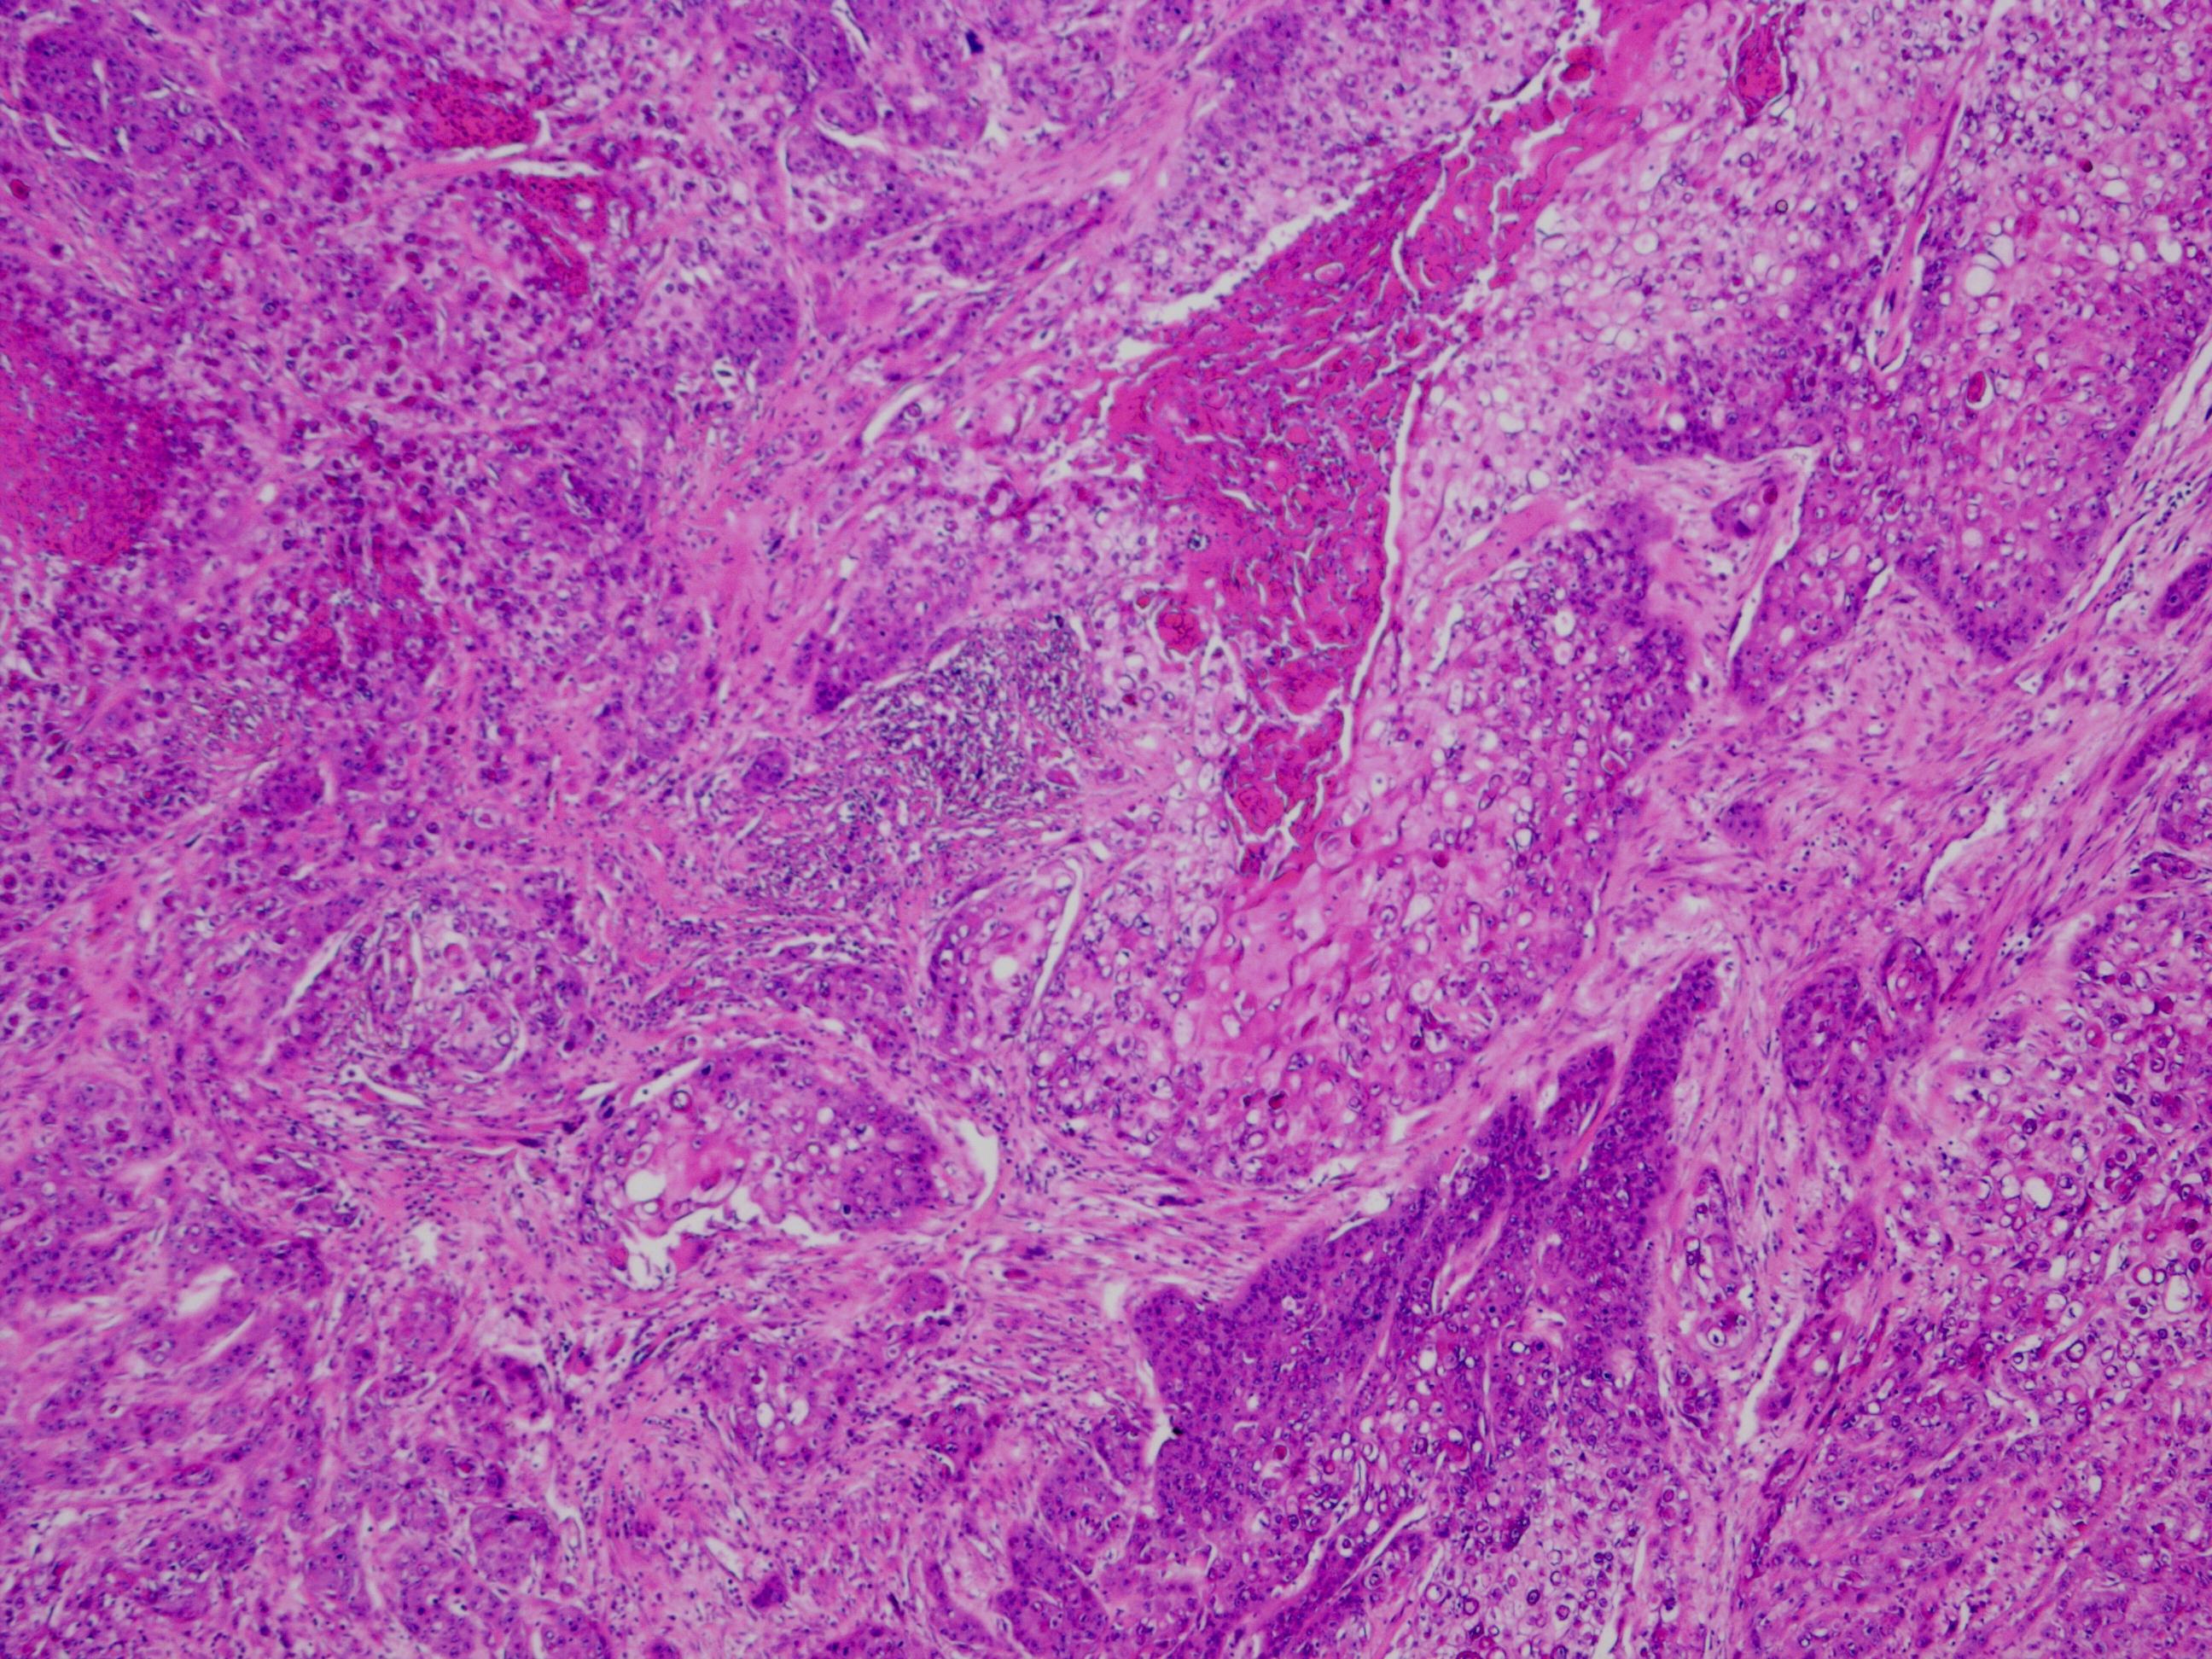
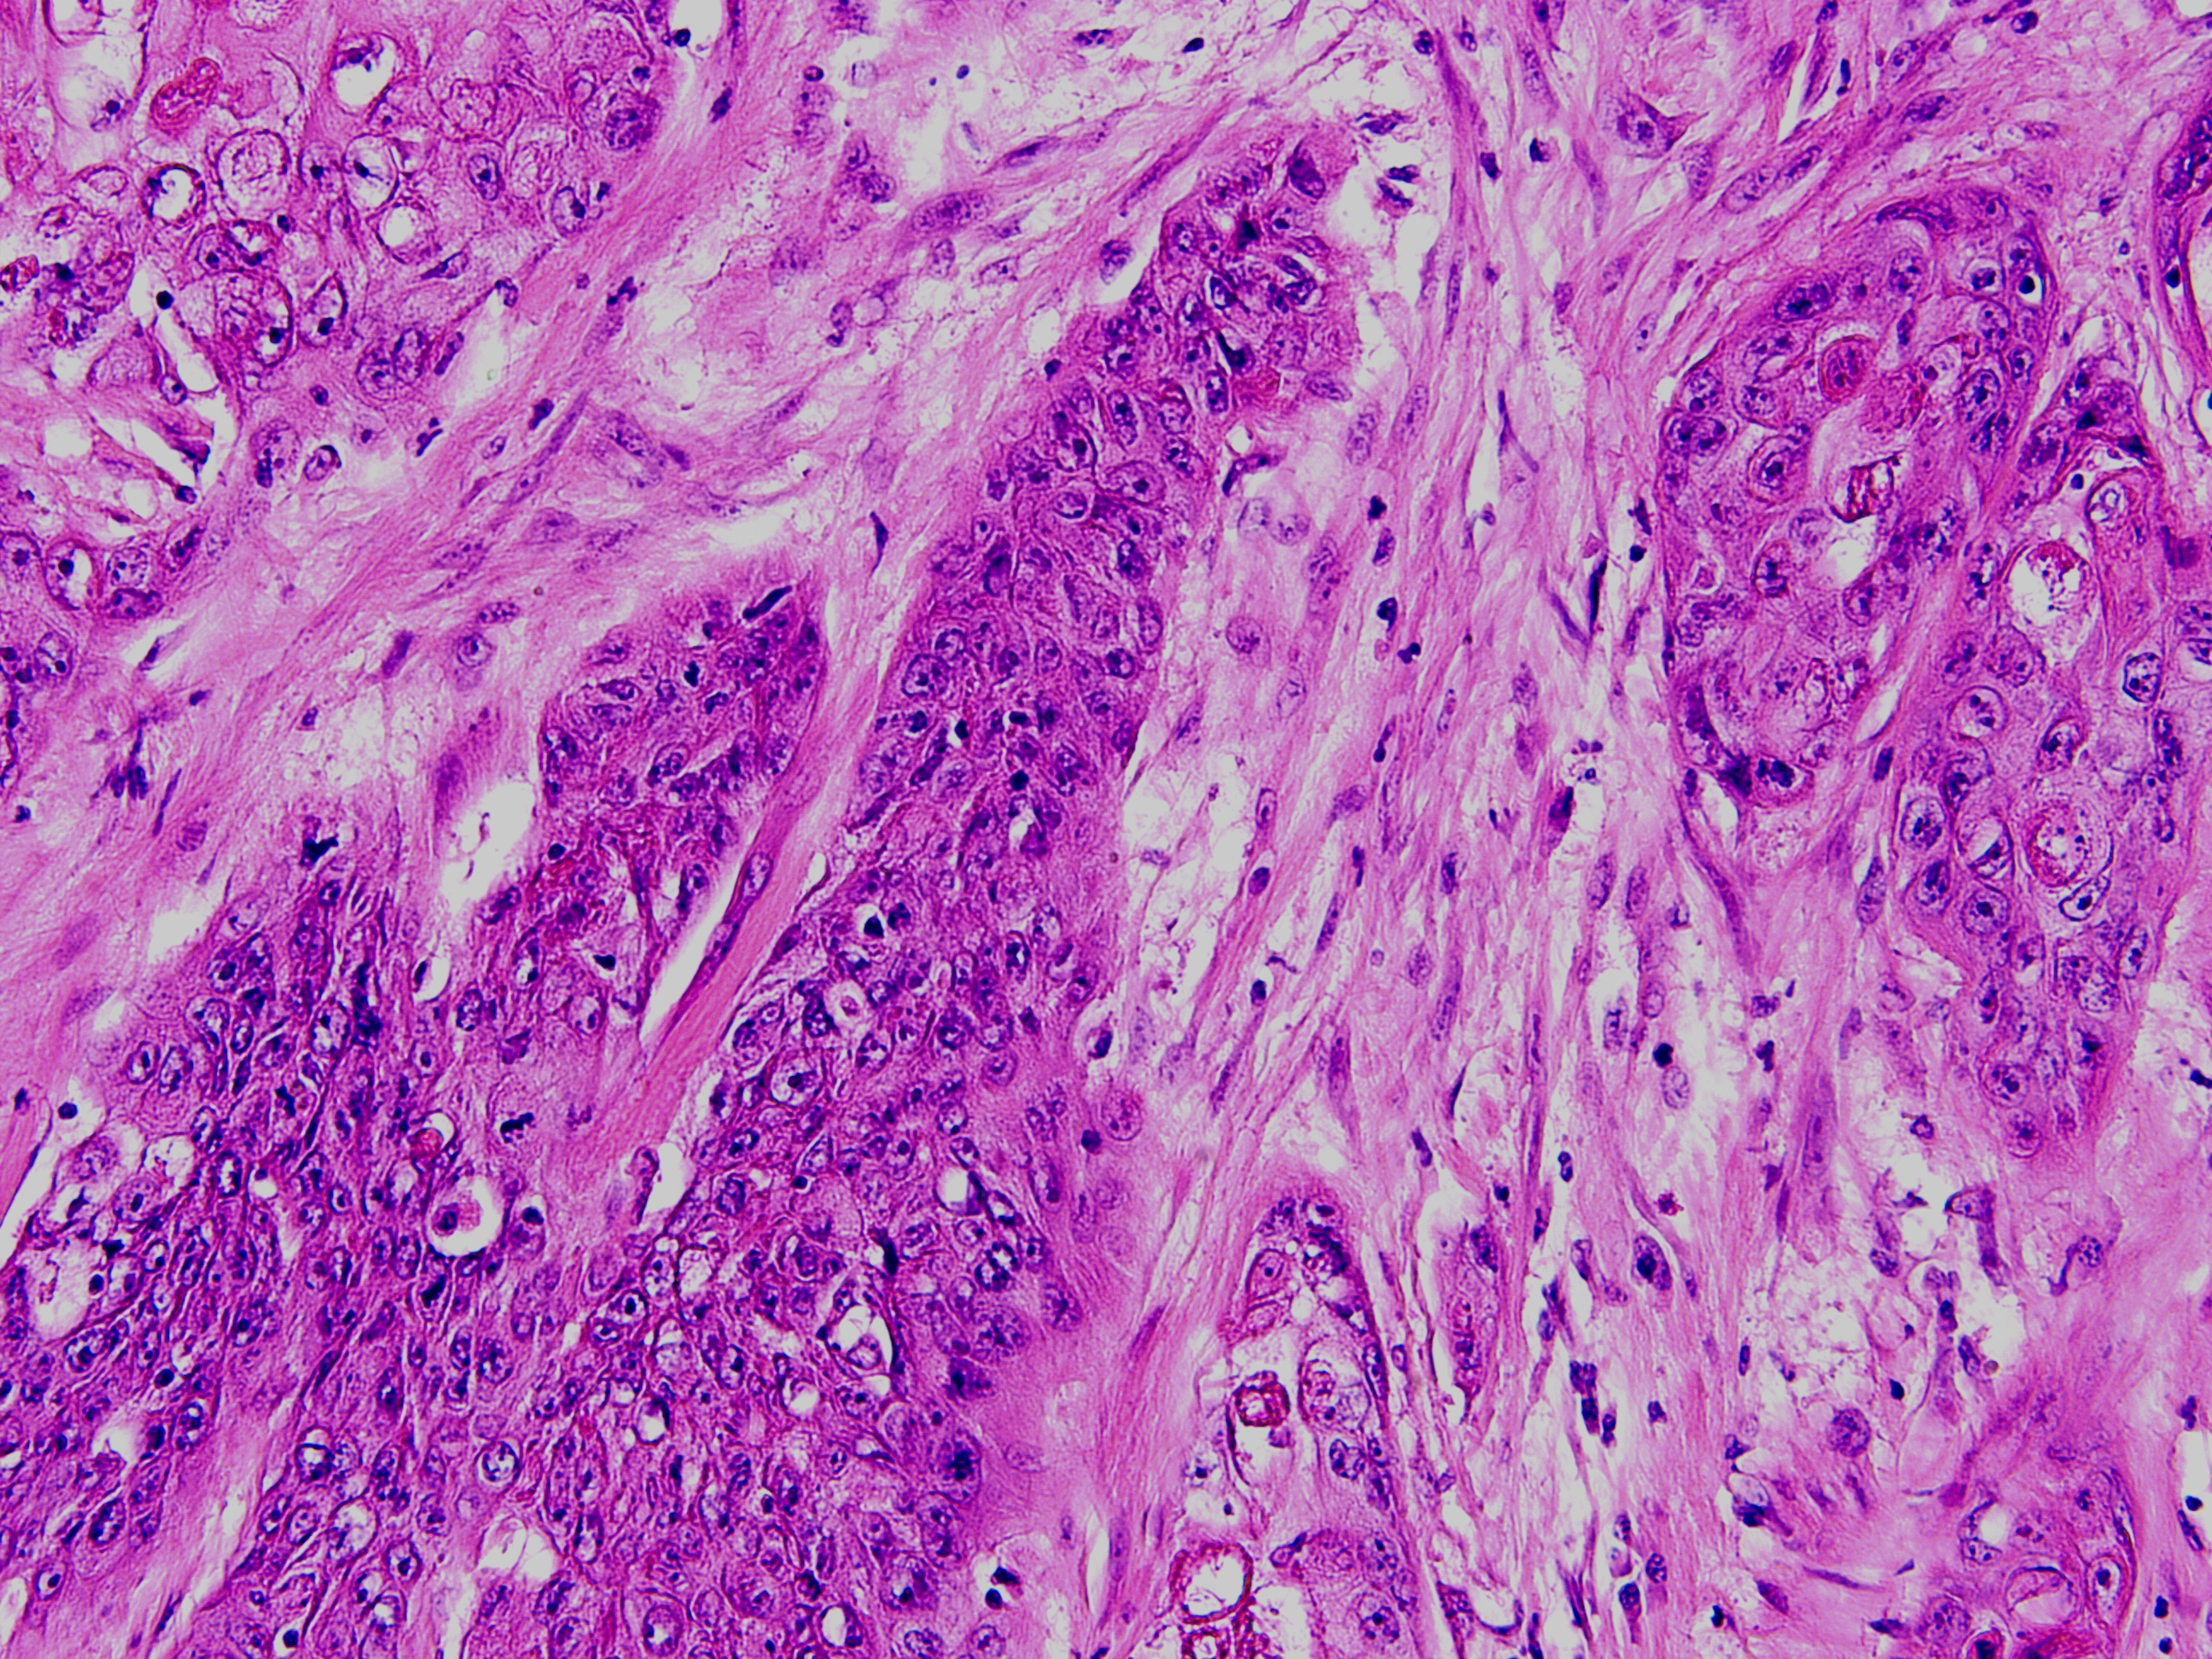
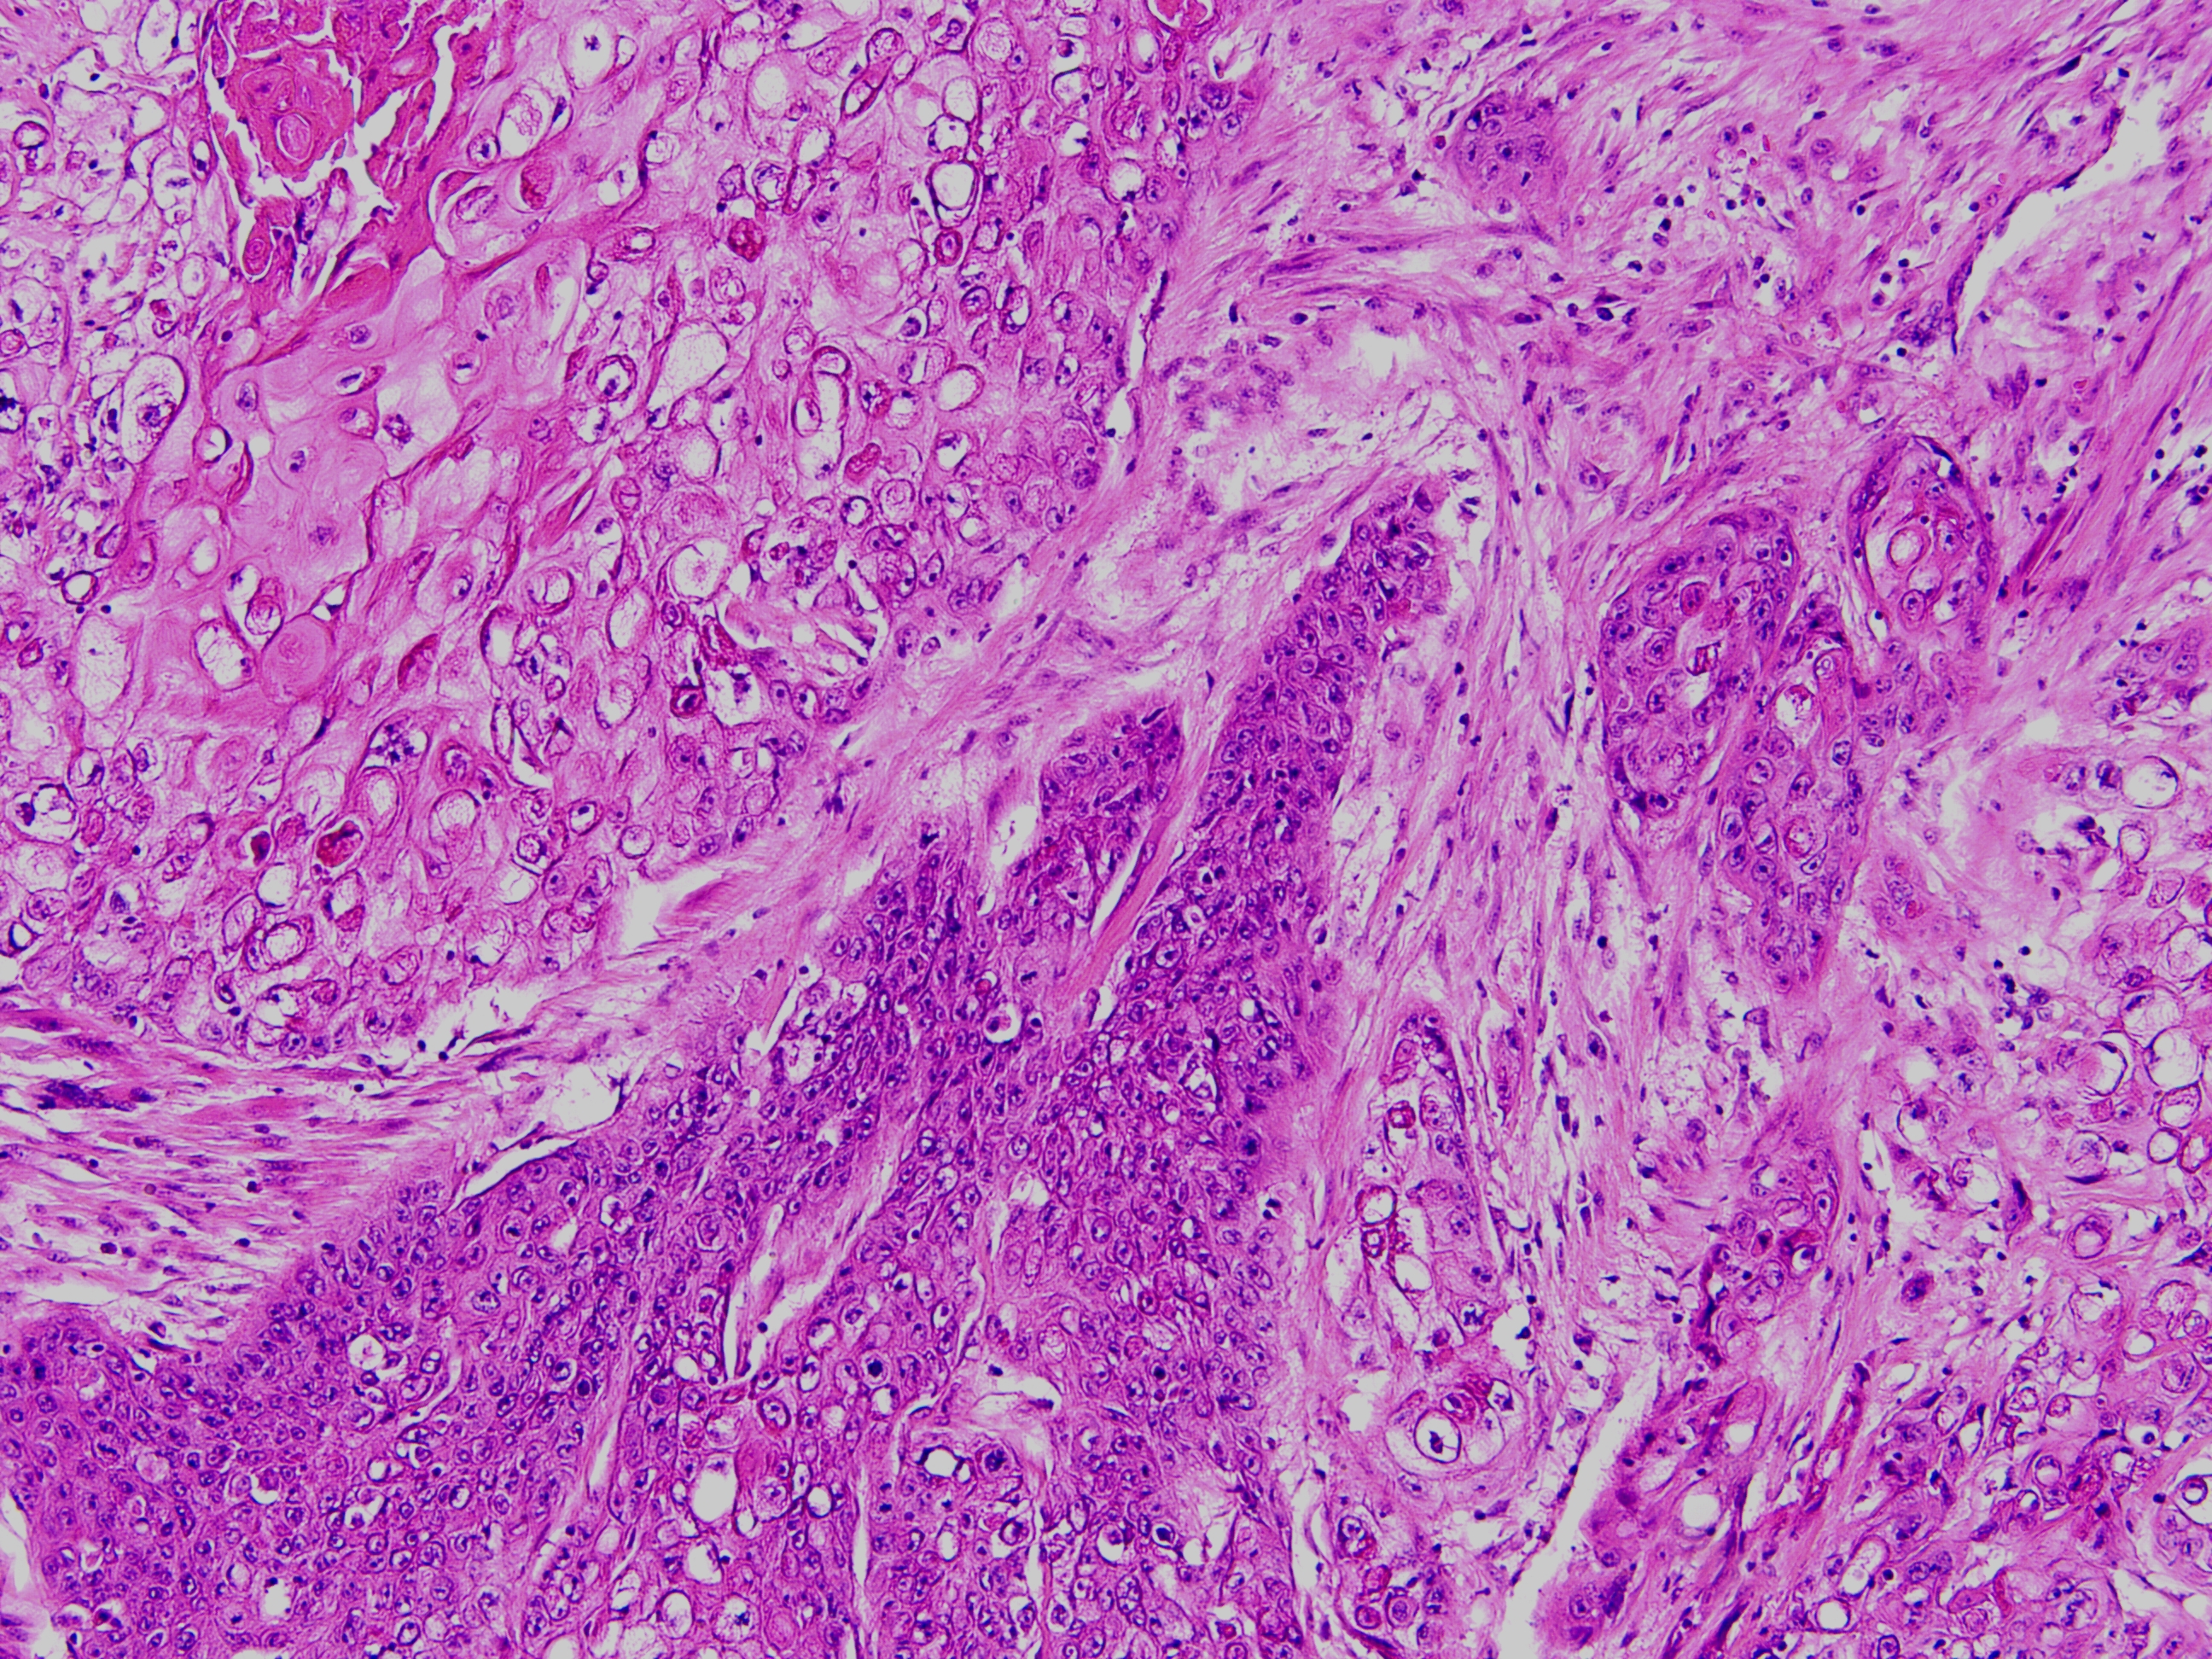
Paraffin section from the tongue, H&E: three views of one area from the core of the tumor at total magnifications of 40×, 200× and 100×, in that order.
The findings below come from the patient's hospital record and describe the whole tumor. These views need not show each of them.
The diagnosis is moderately differentiated oral squamous cell carcinoma. The patient's record lists intravascular tumor emboli. No evidence of perineural invasion or lymph node metastasis is recorded. The surgical margin was recorded as negative.